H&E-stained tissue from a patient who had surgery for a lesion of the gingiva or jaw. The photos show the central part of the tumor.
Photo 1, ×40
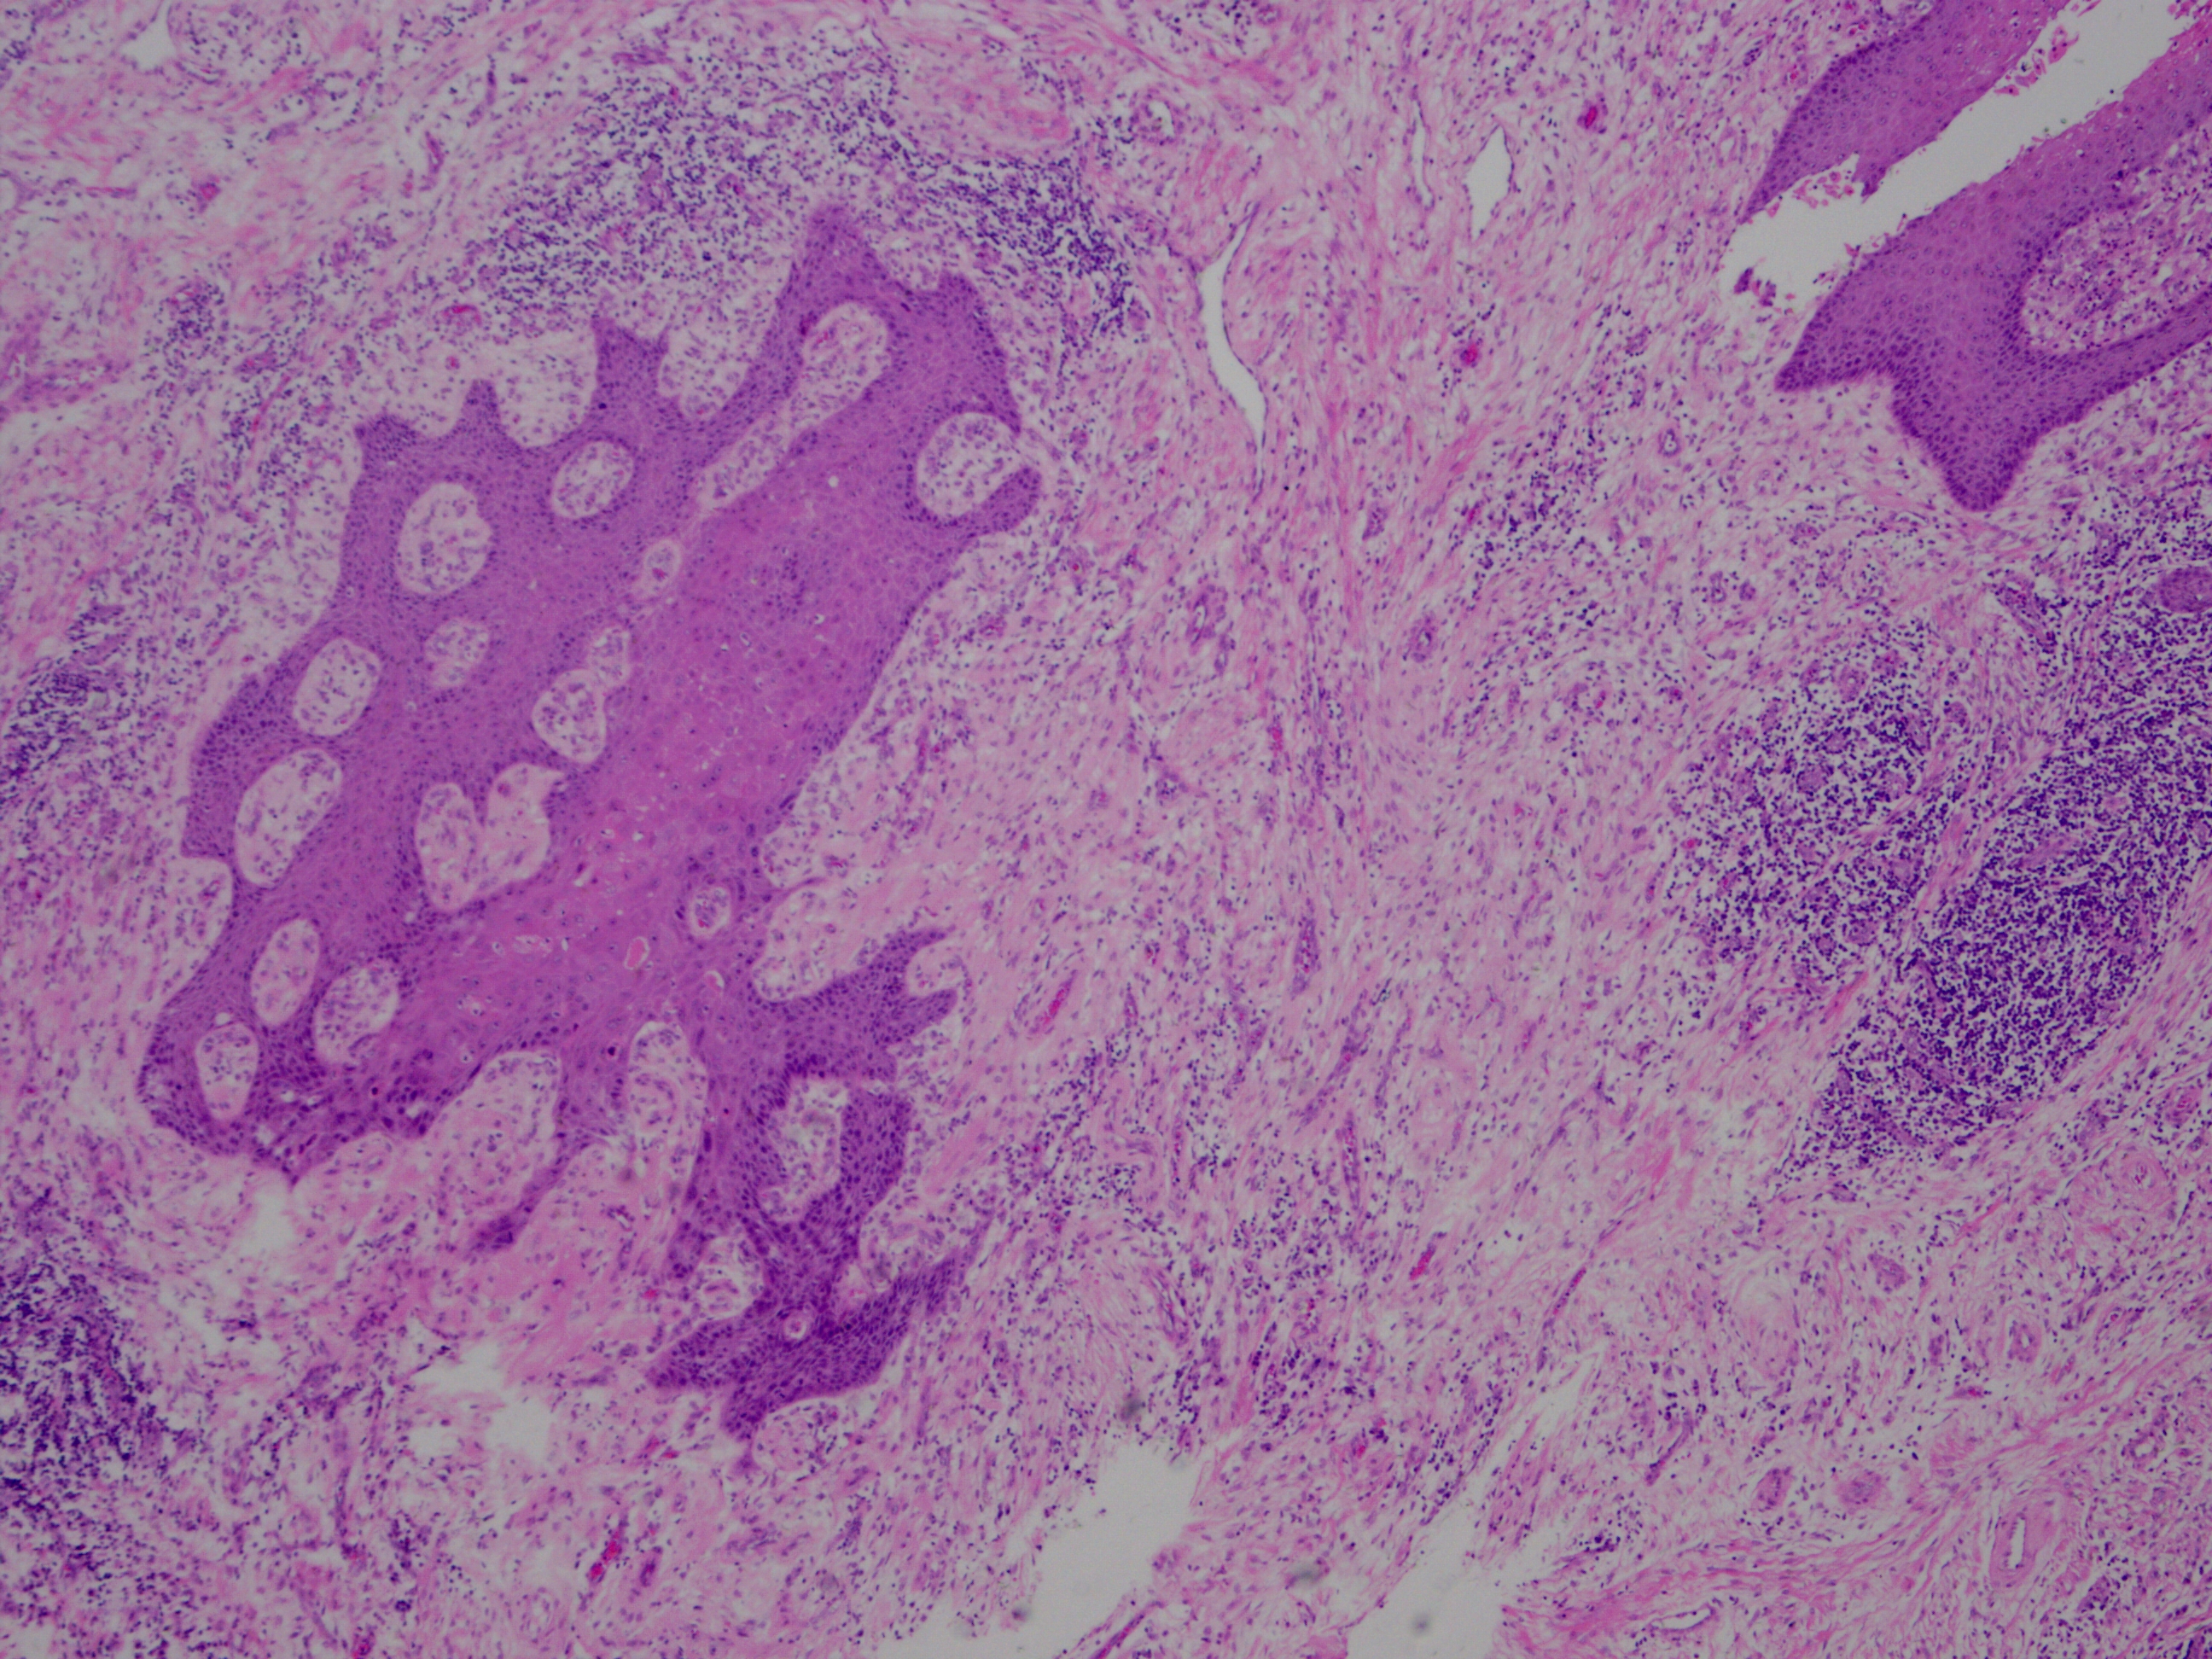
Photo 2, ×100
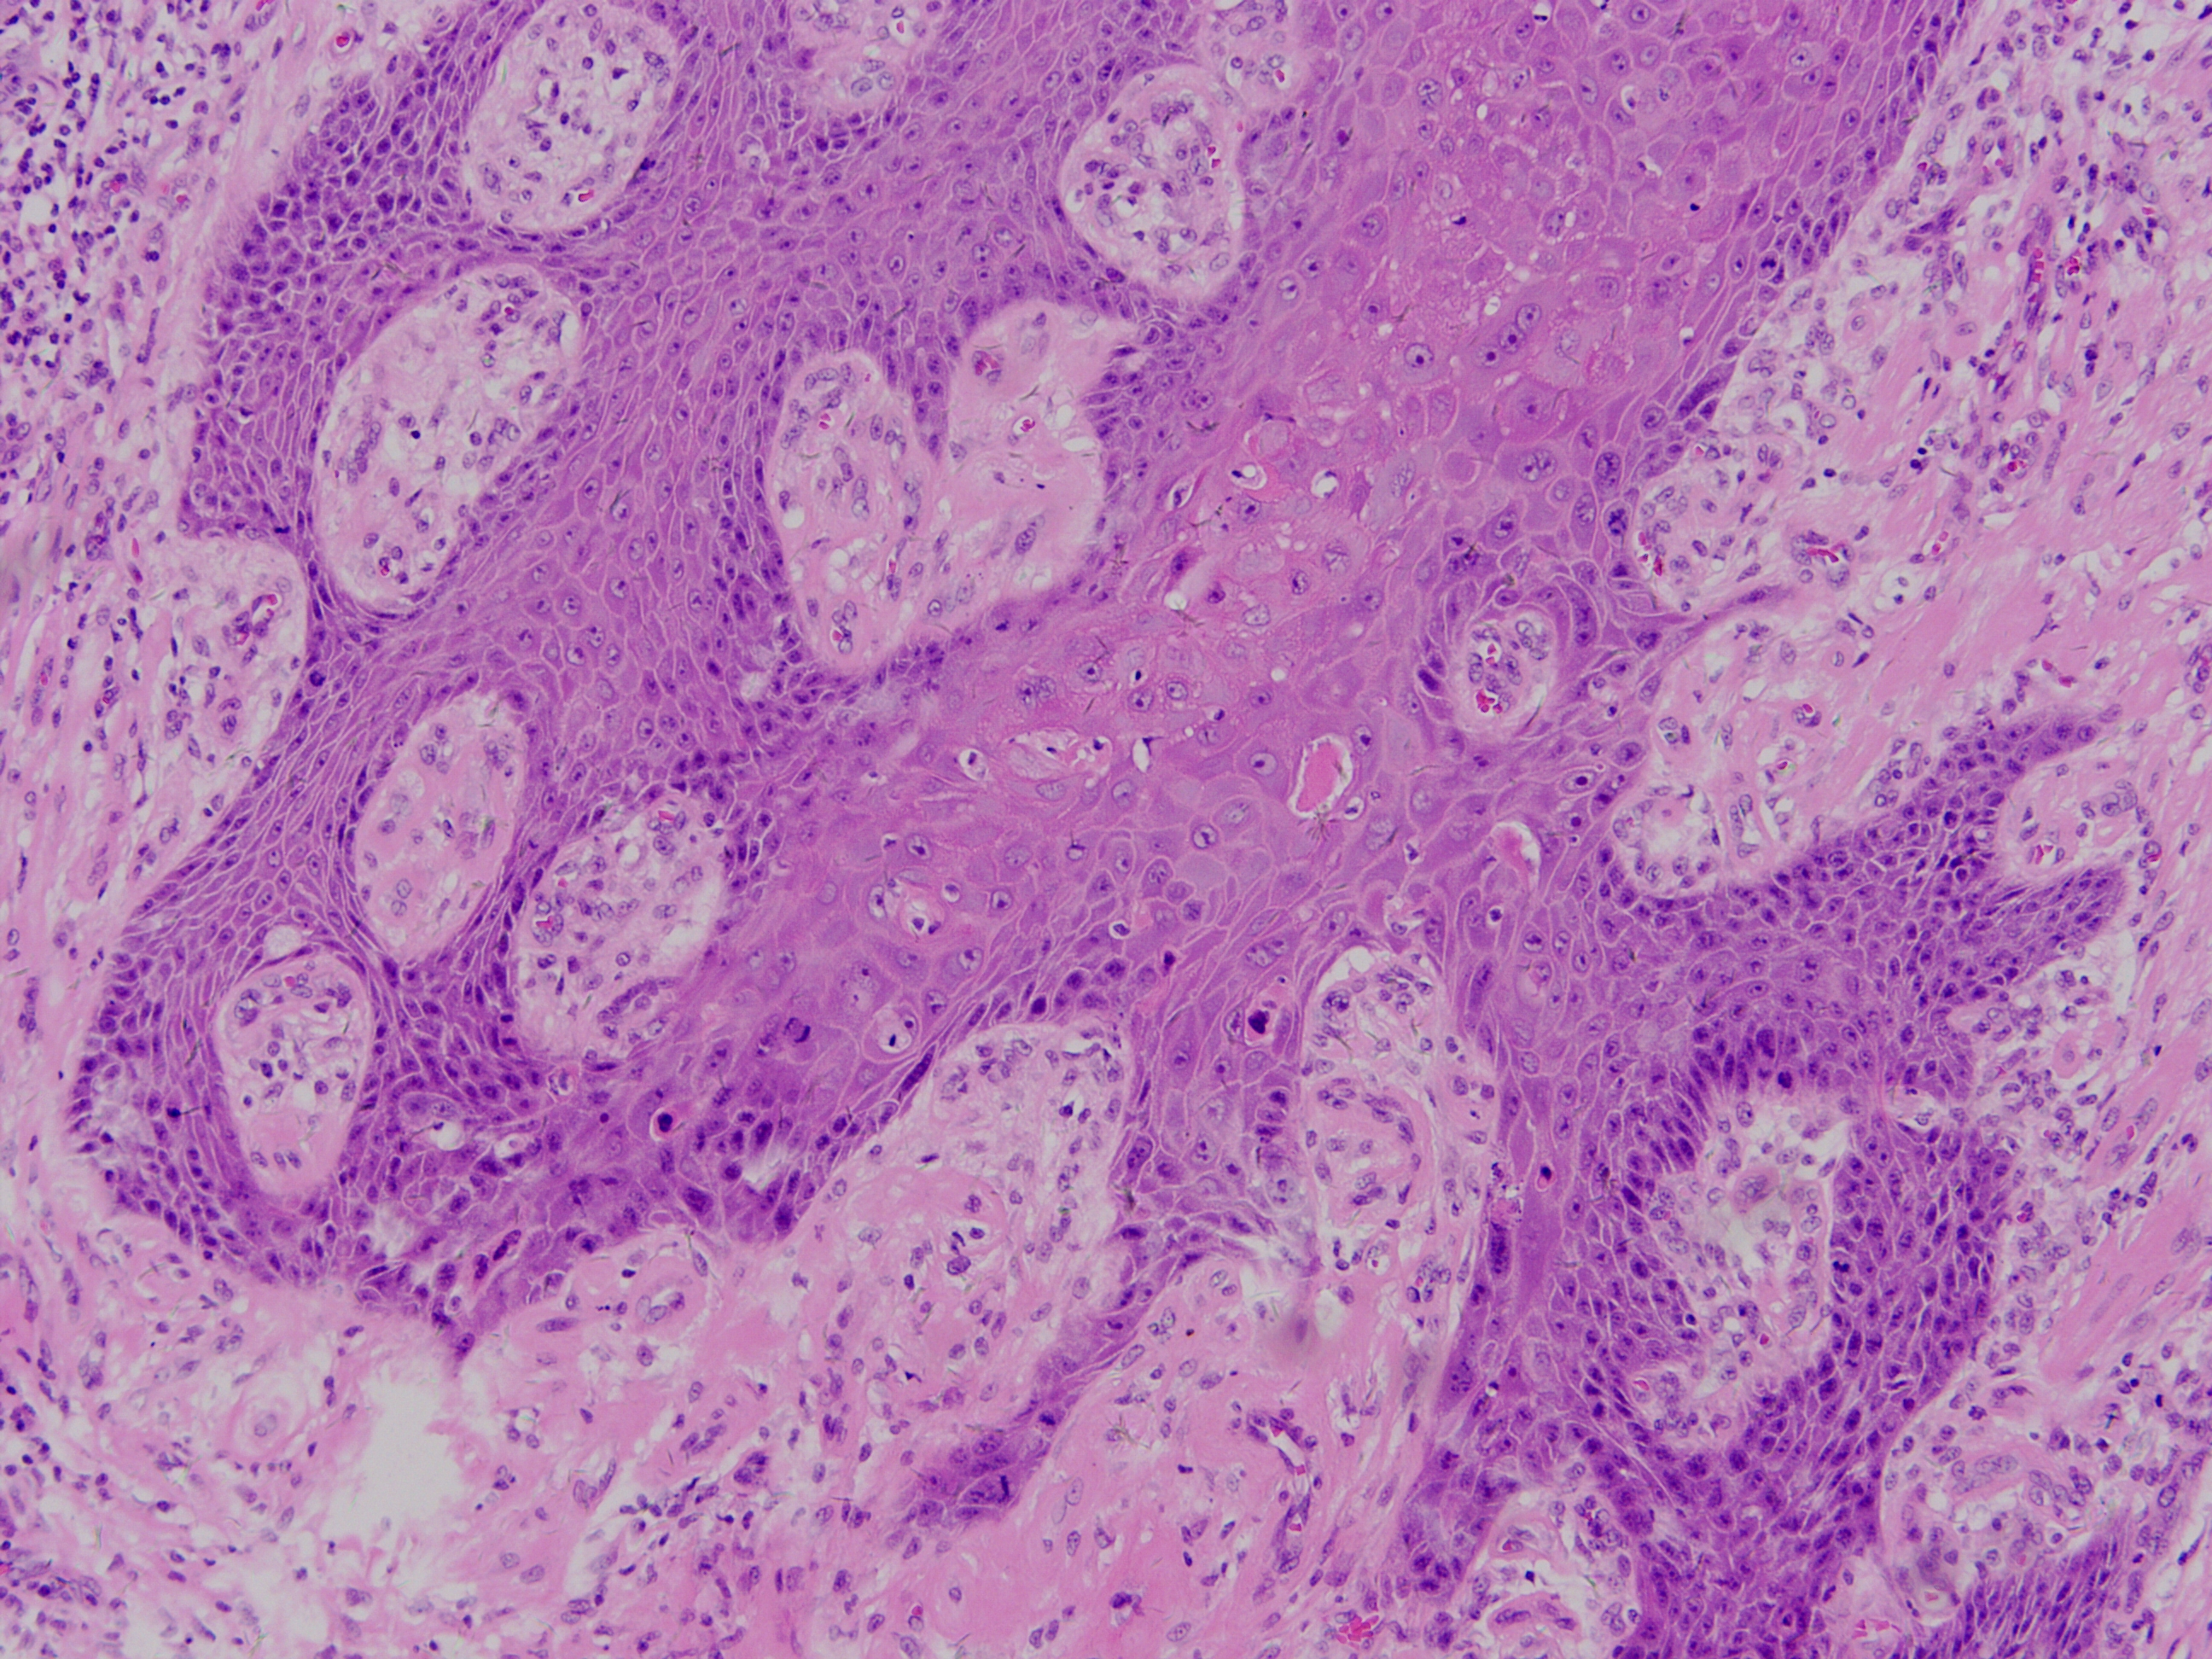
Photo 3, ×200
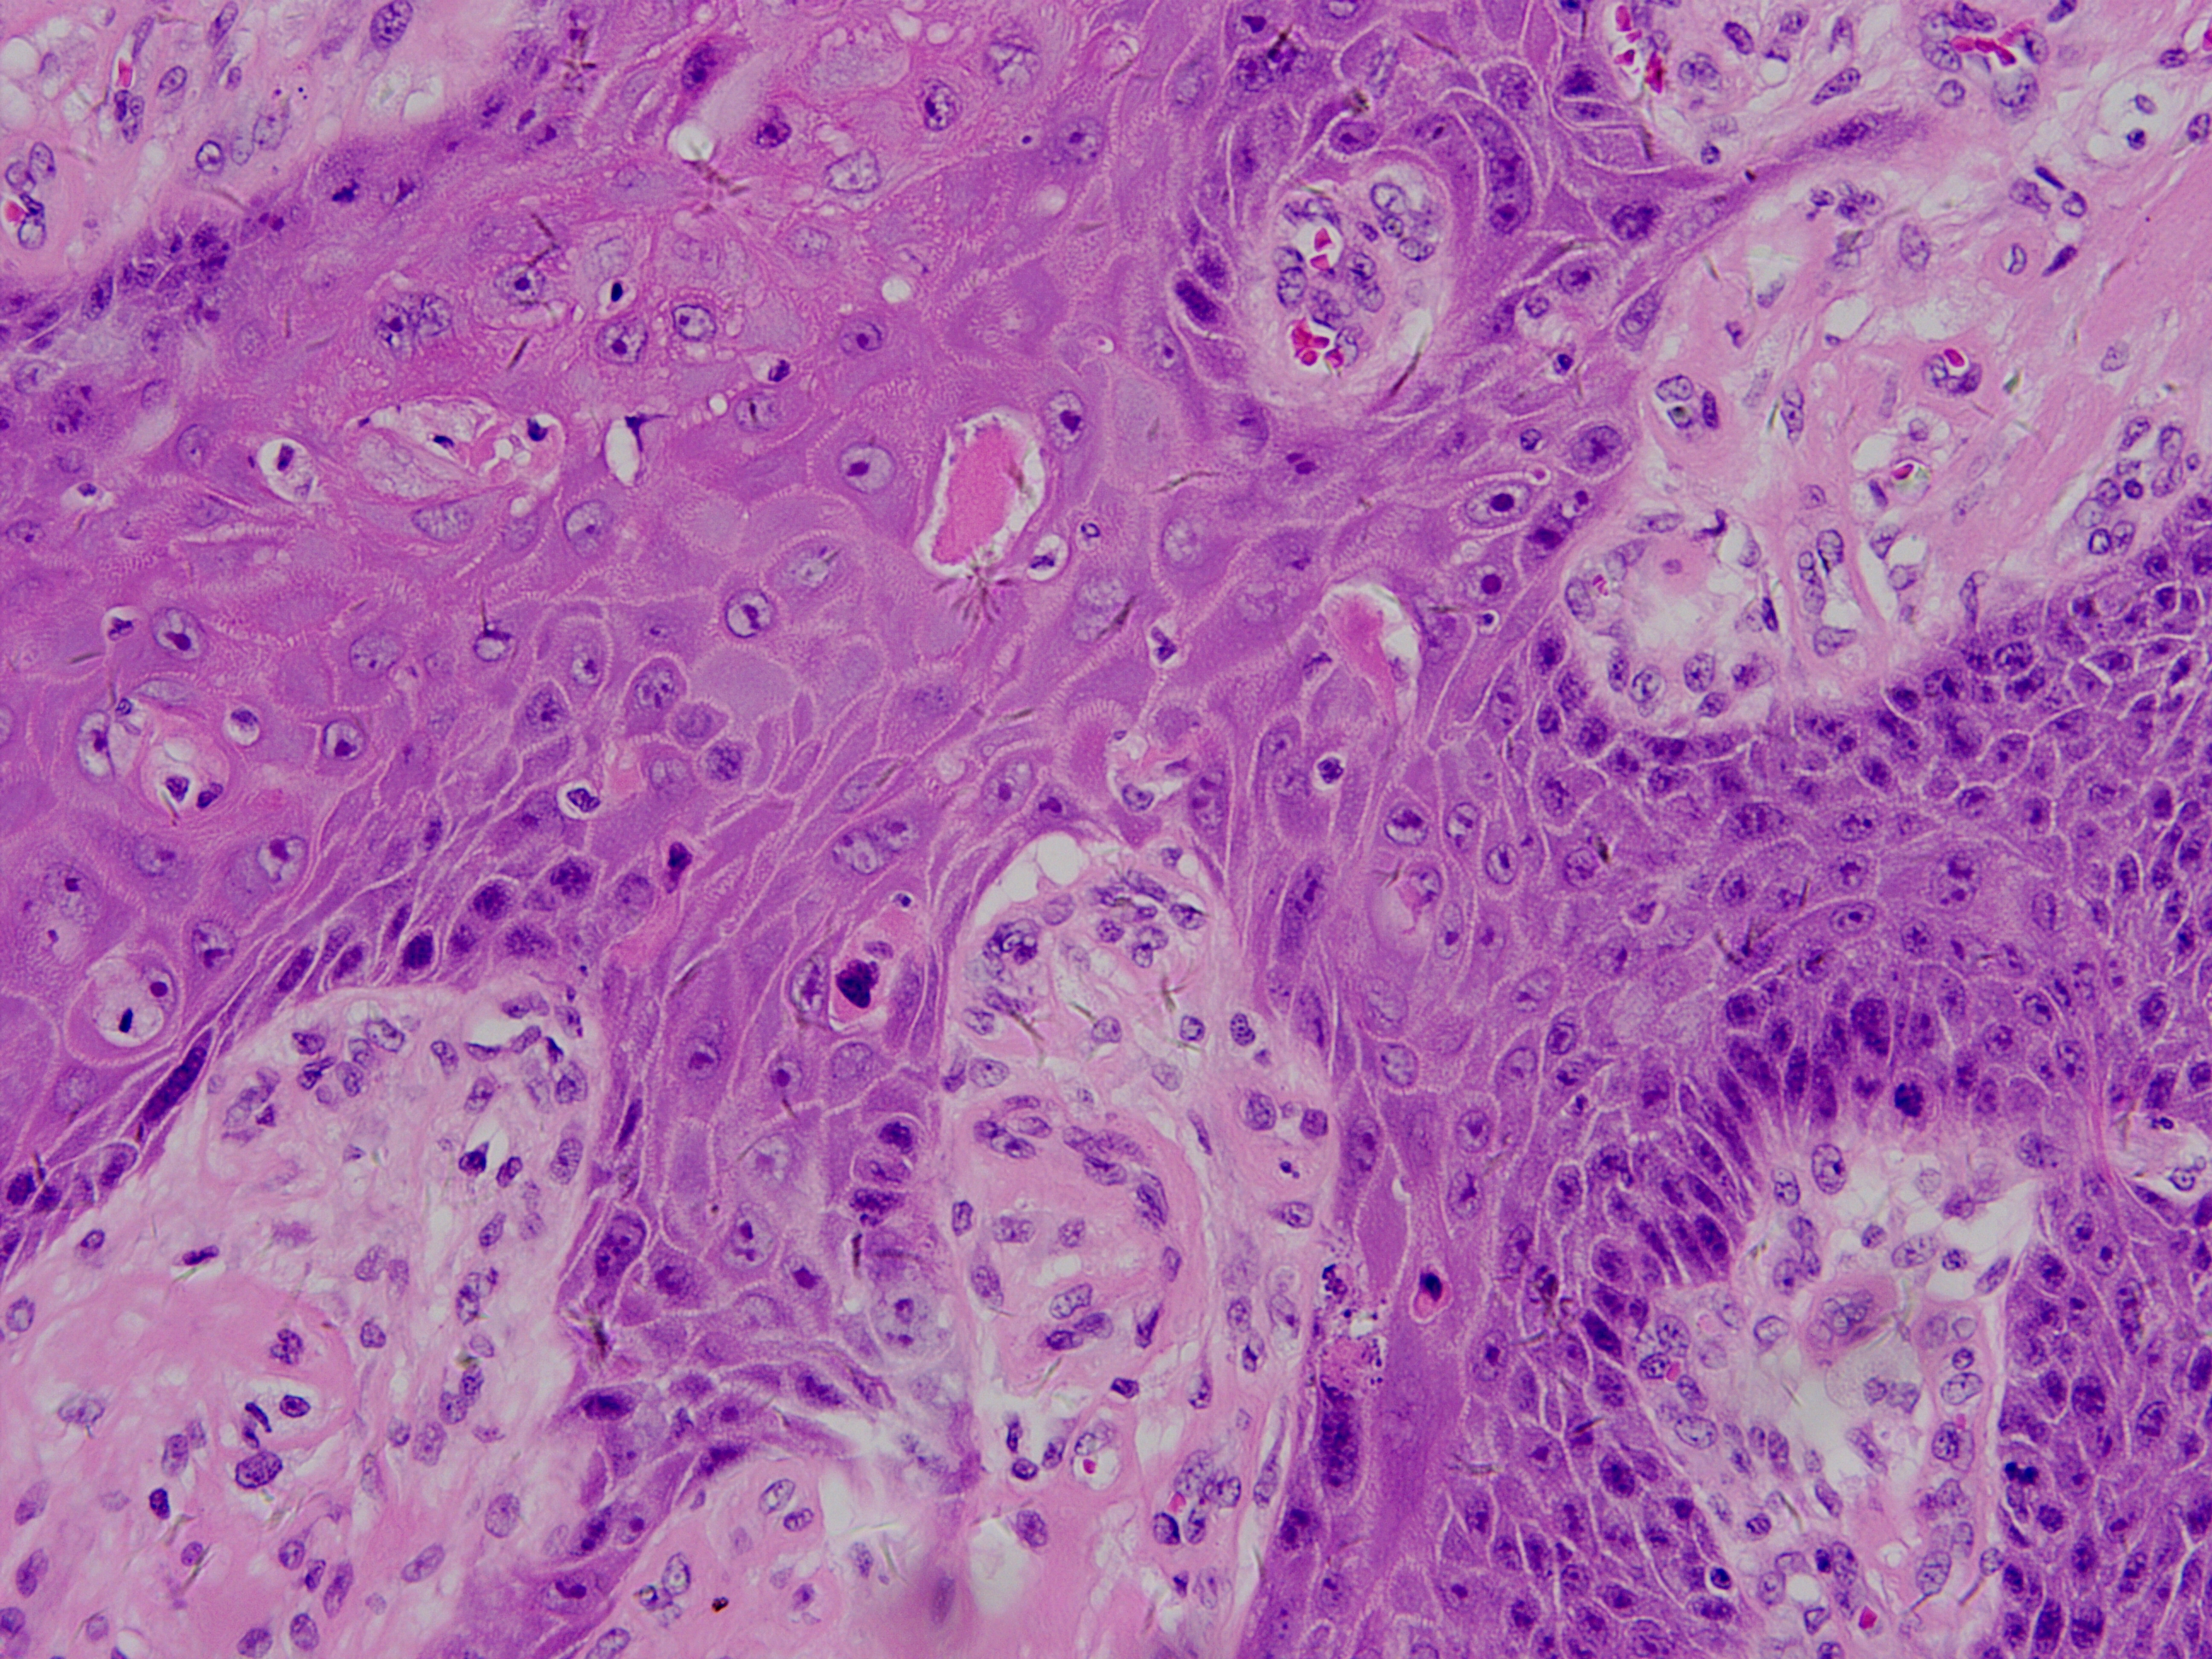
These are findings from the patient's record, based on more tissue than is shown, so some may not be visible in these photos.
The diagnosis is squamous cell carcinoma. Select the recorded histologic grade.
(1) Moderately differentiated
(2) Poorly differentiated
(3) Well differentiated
Answer: (3) Well differentiated.
There is no record of perineural invasion, vascular invasion or metastasis to head and neck lymph nodes. The record gives the resection margin as negative.